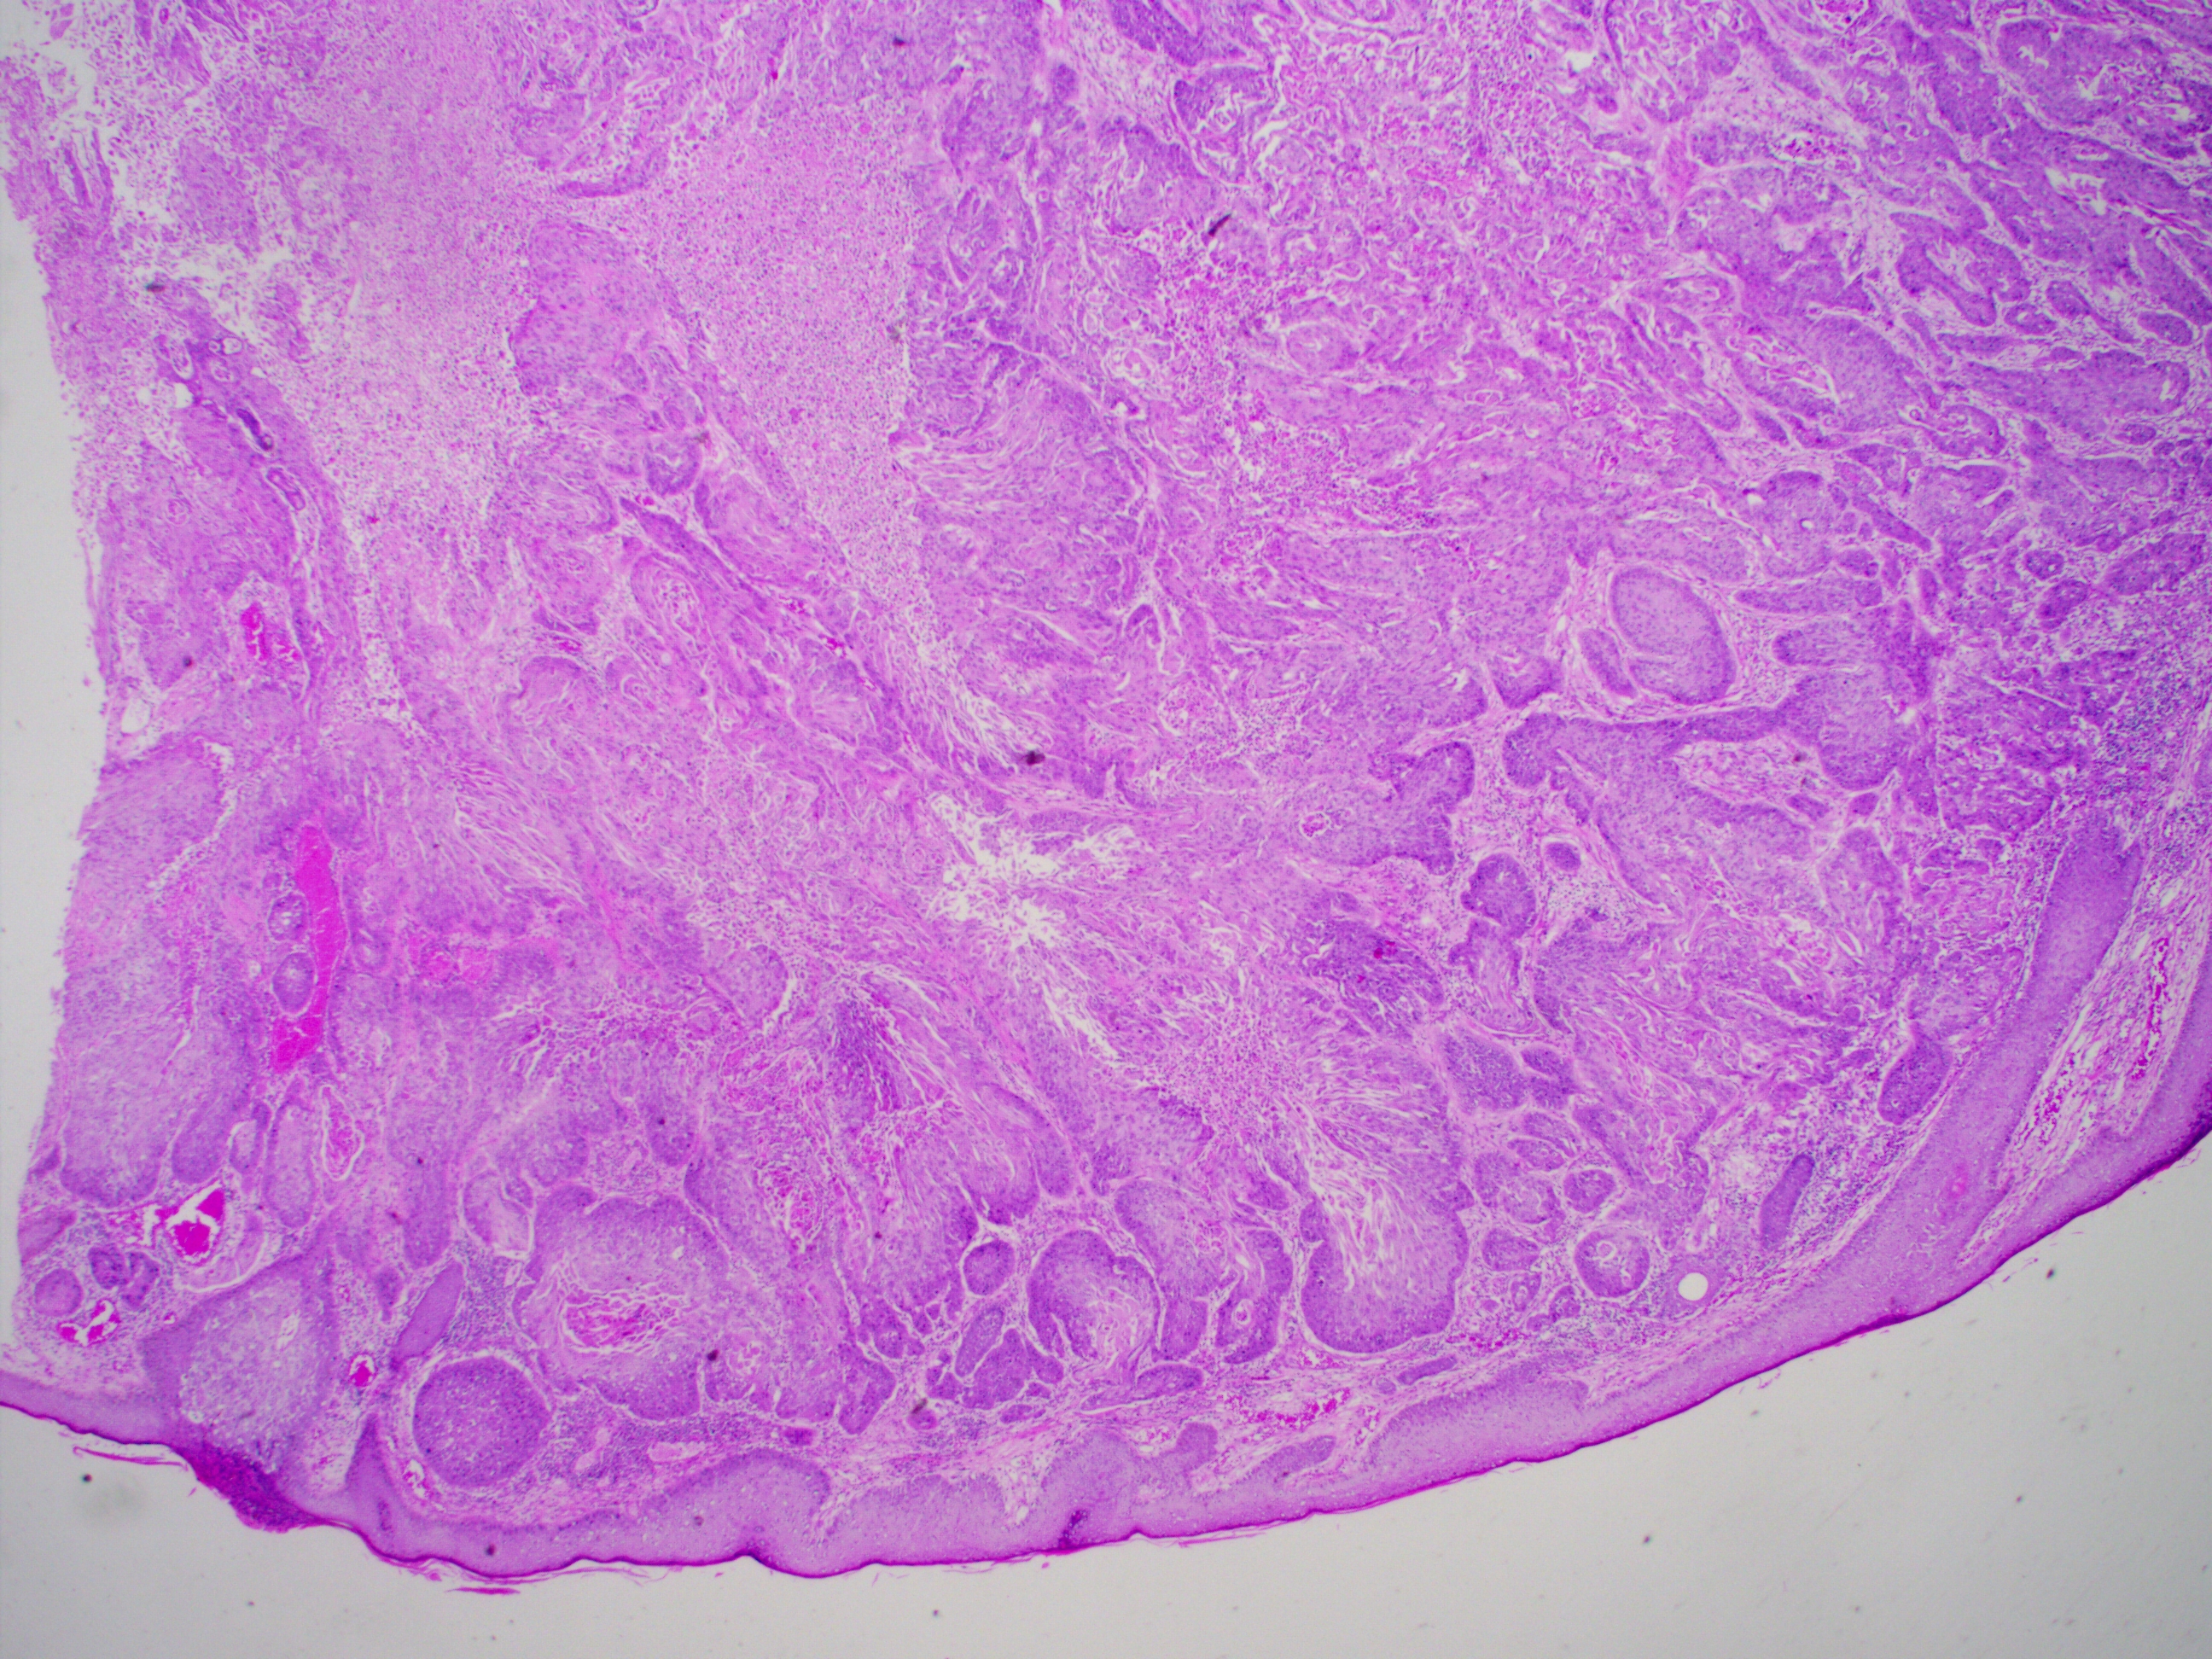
View 1: original magnification ×20.
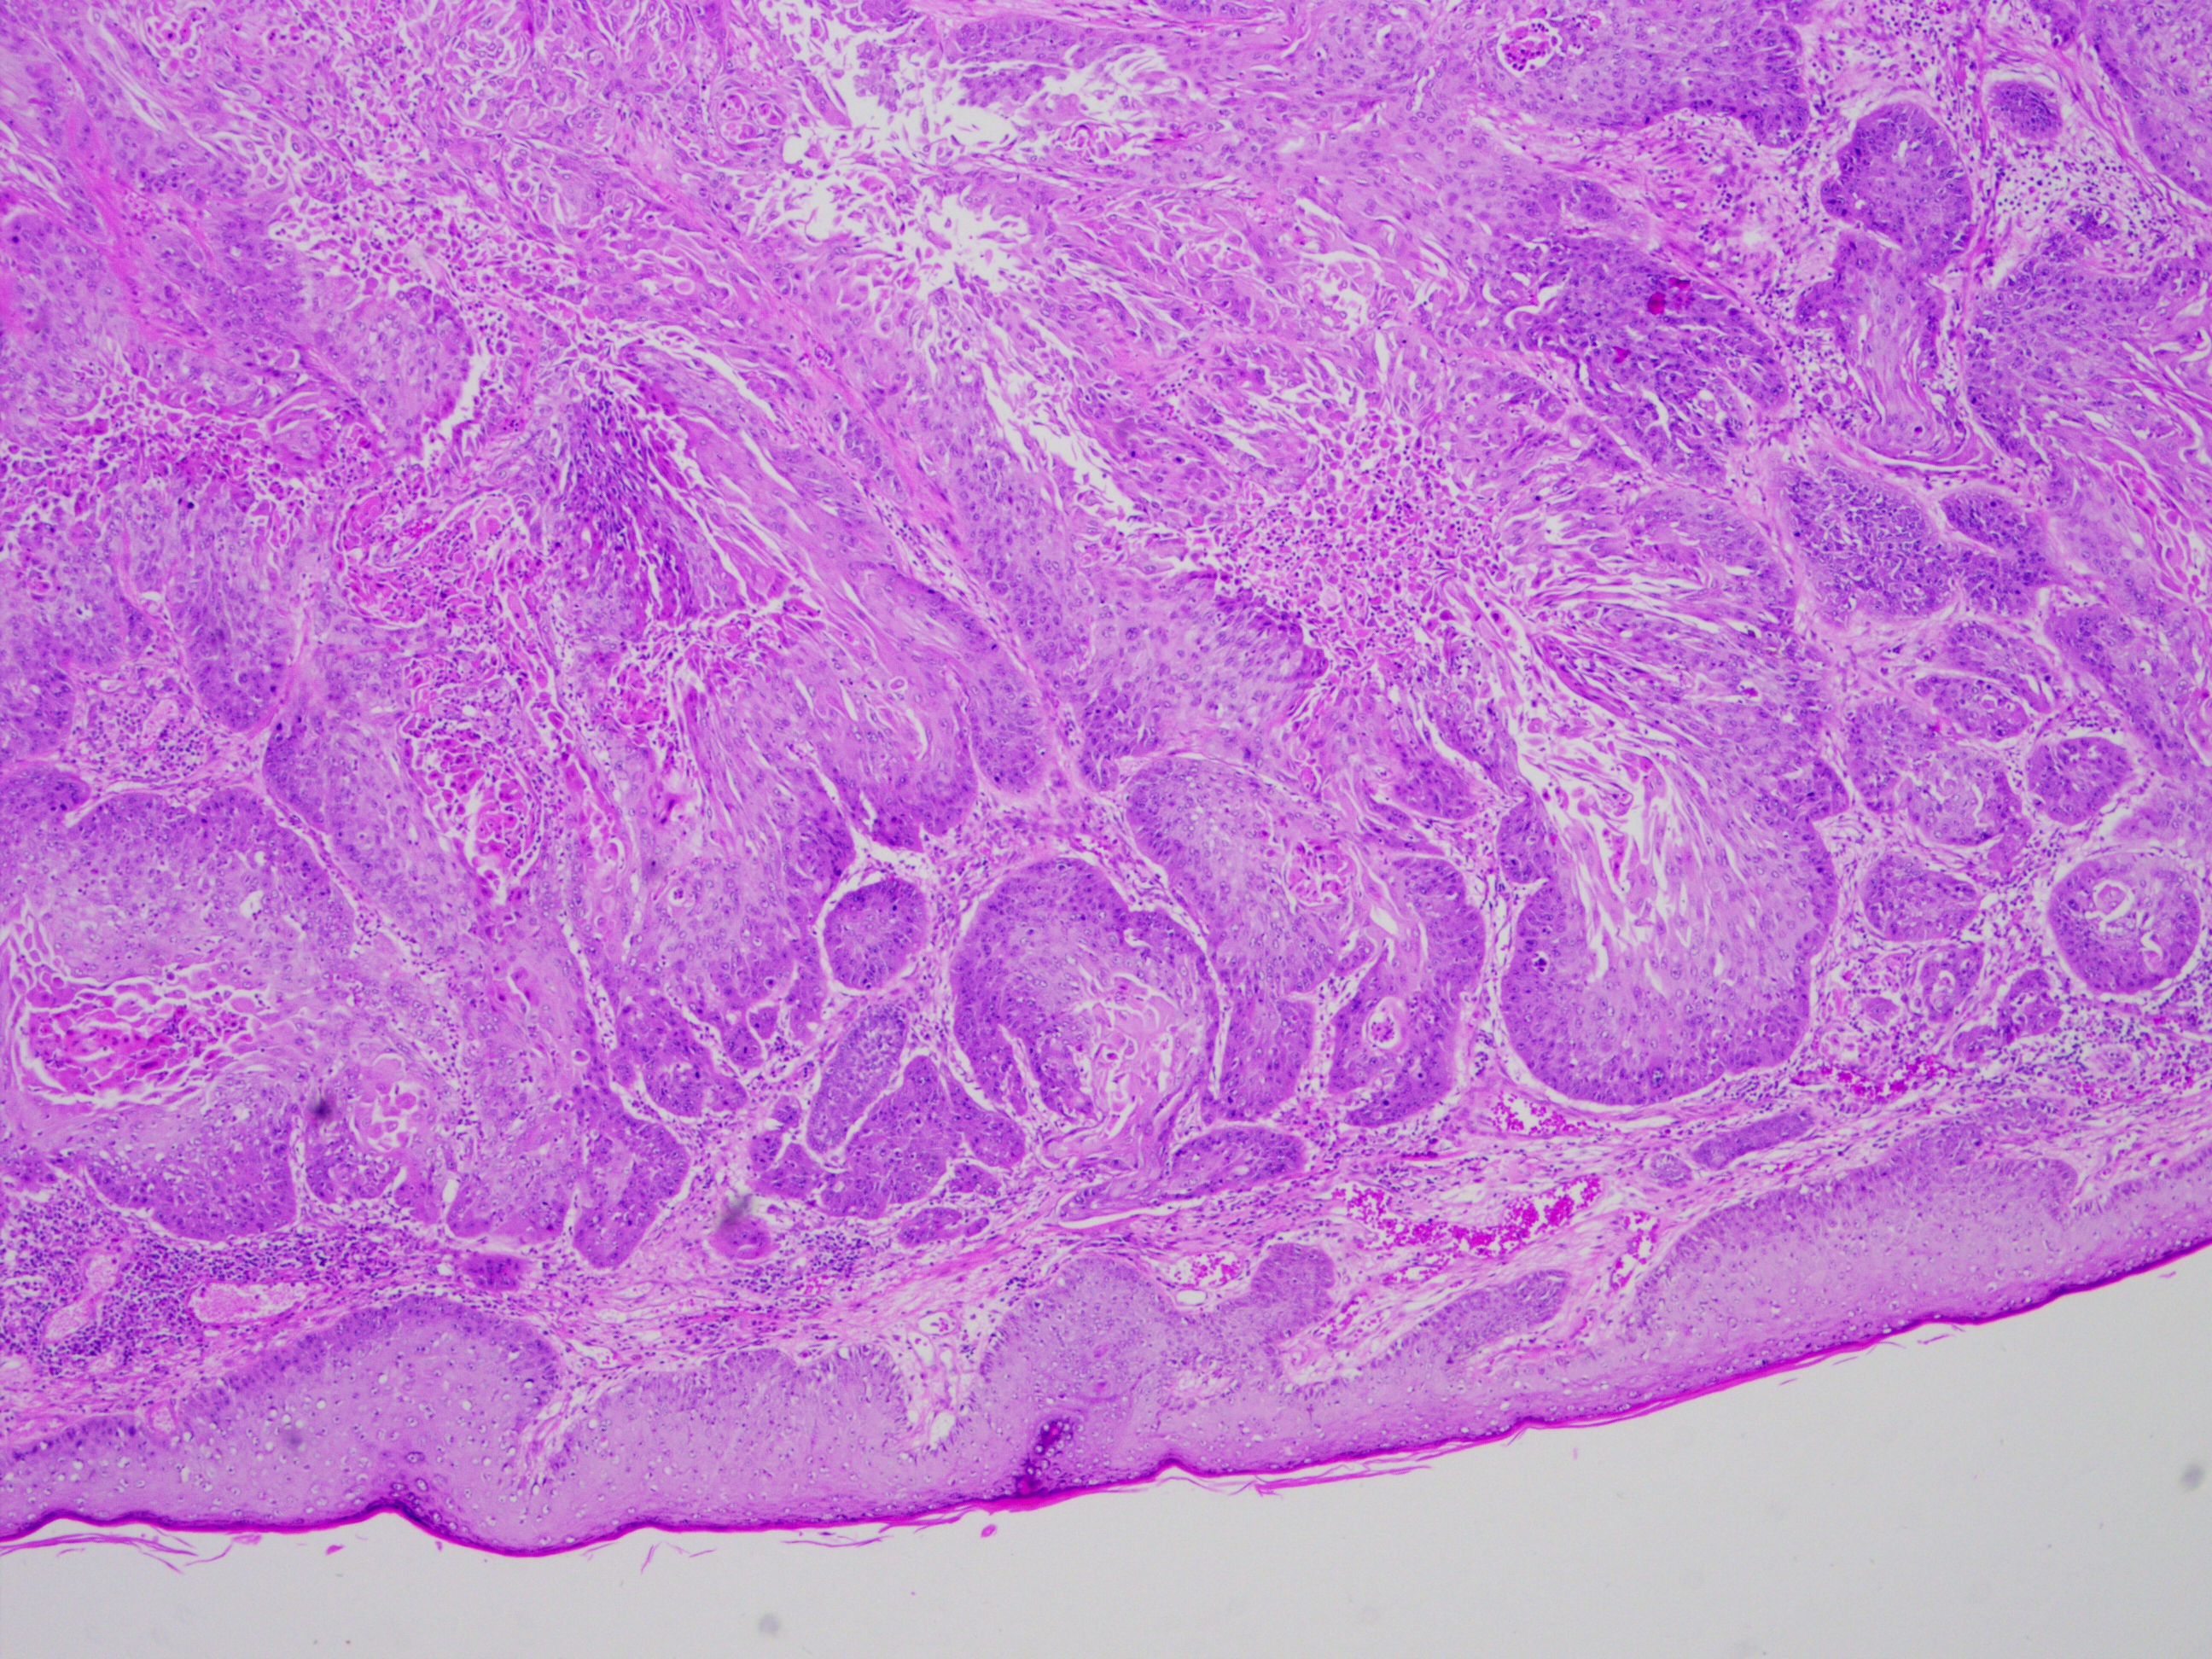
View 2: original magnification ×40.
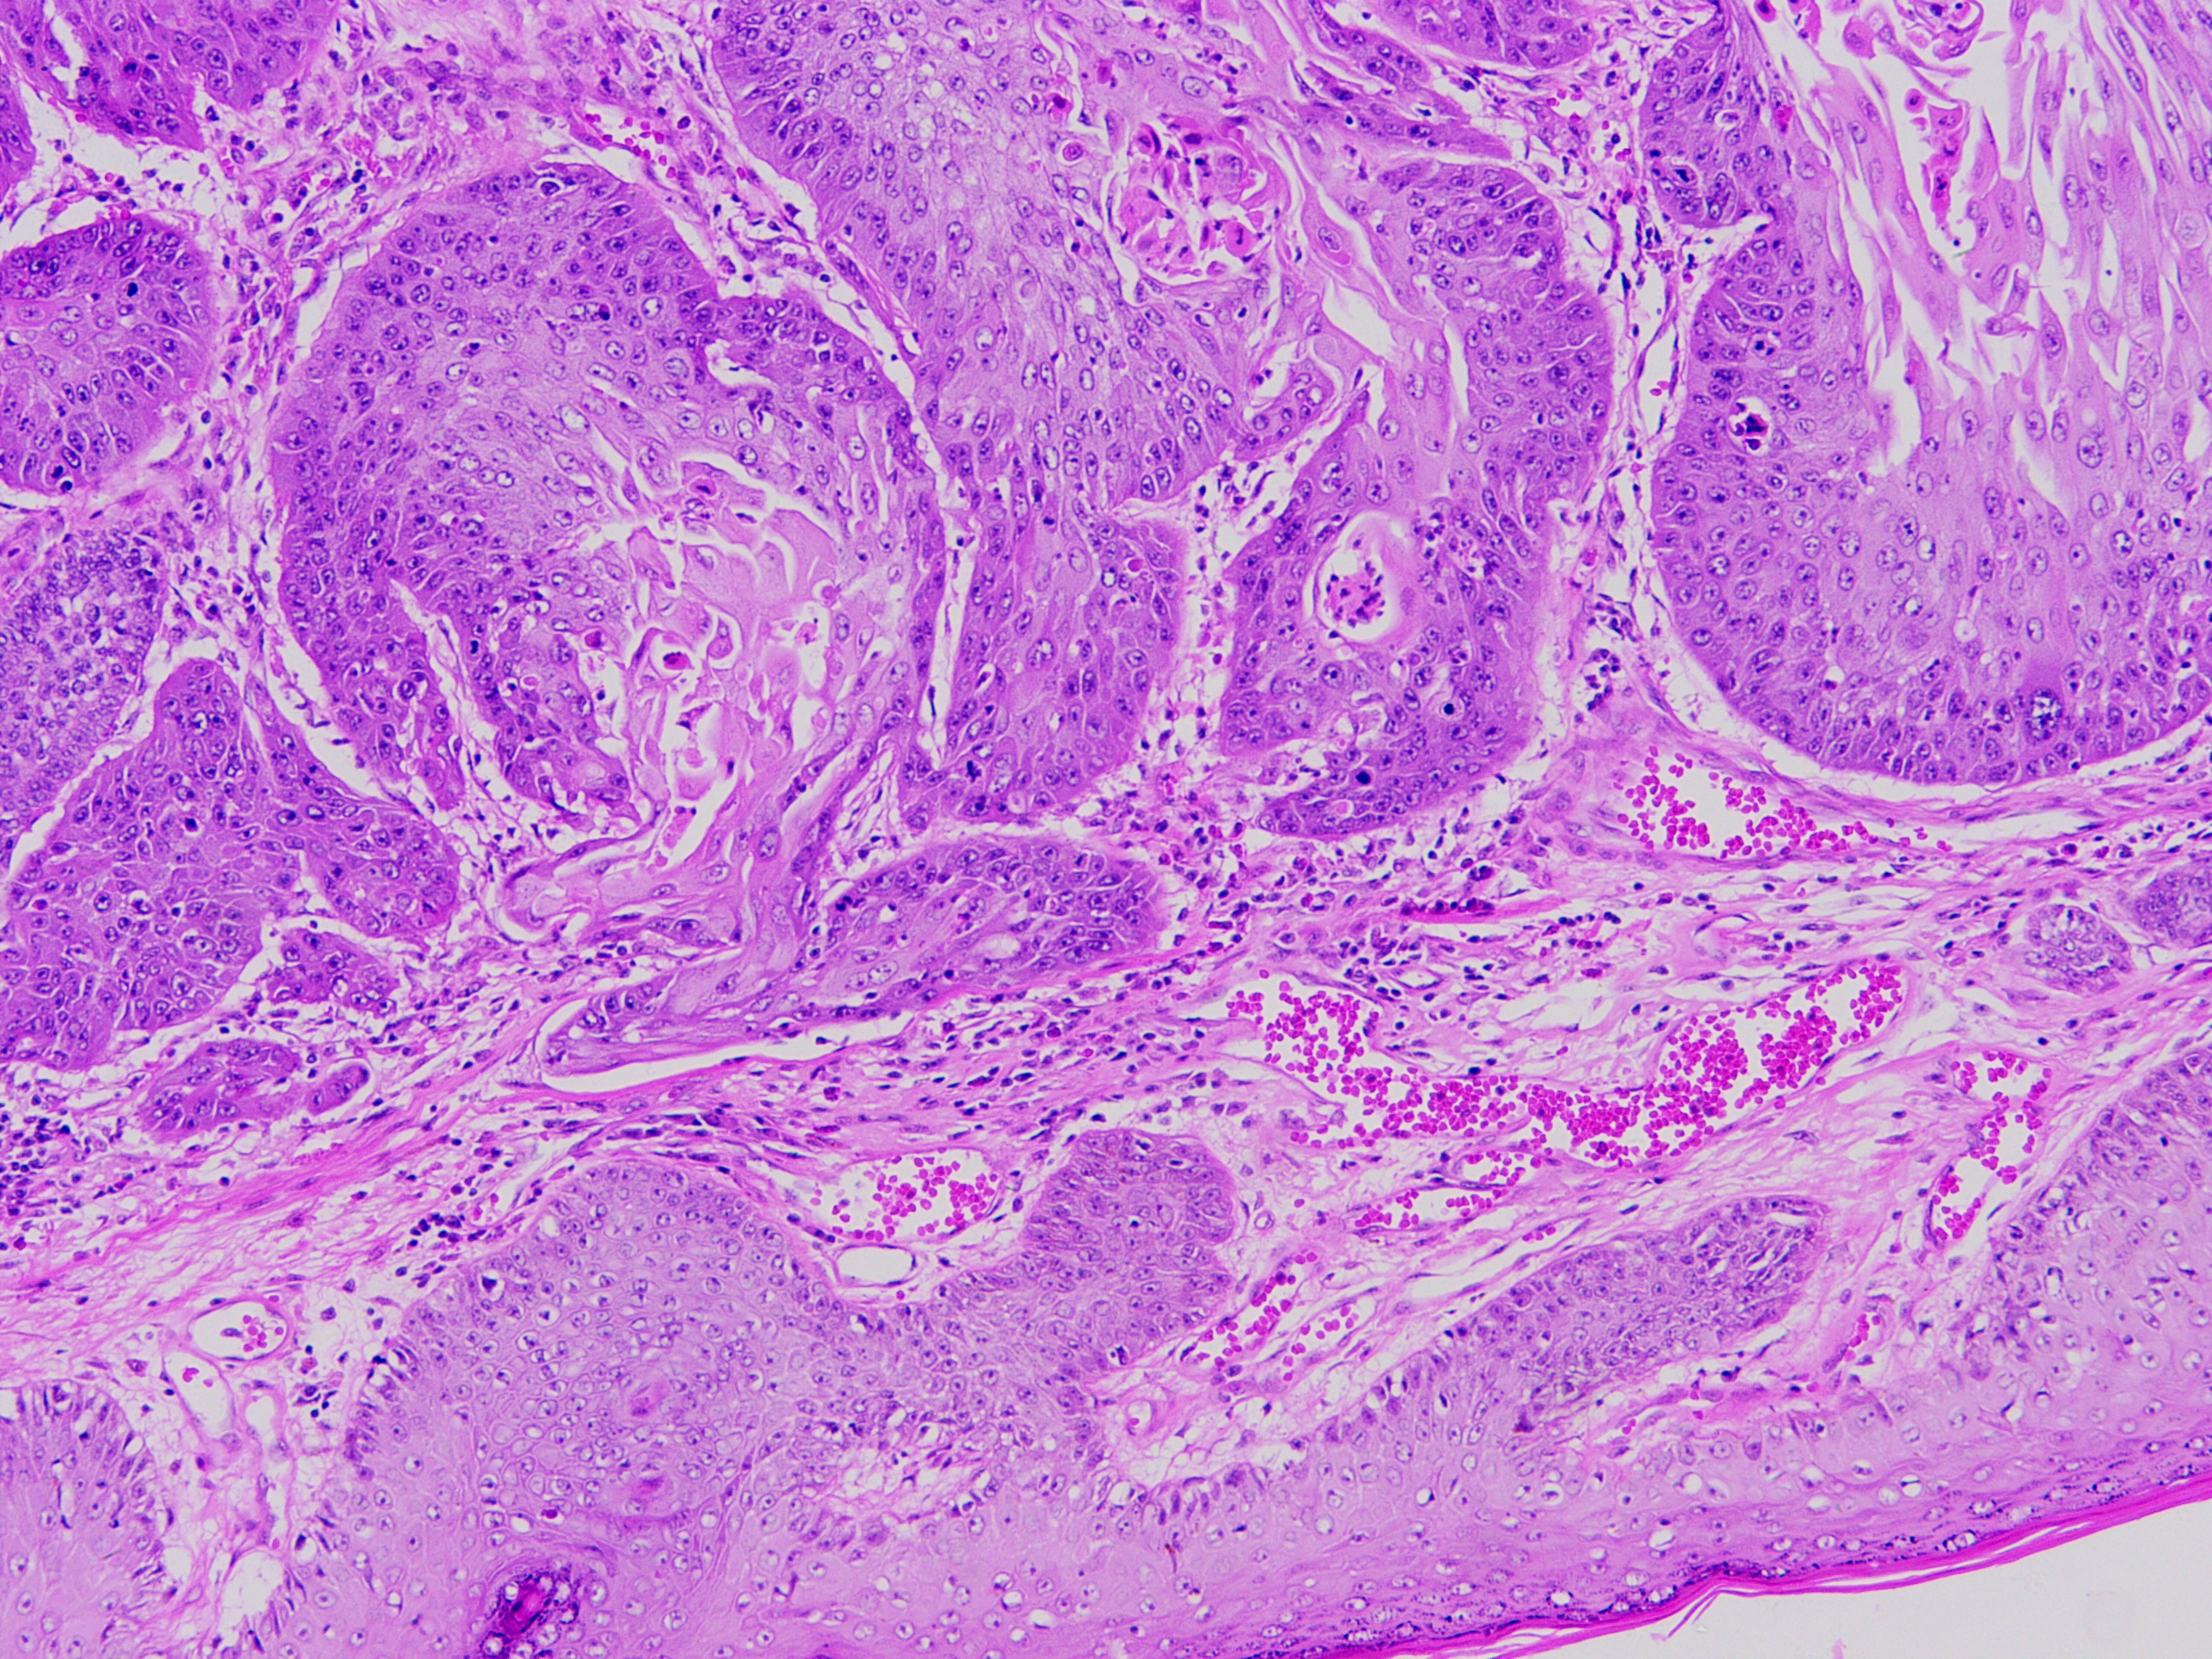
View 3: original magnification ×100.
Histology of a lesion of the buccal mucosa (H&E). The pathologist photographed the tumor.
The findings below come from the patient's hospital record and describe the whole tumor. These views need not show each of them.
{"diagnosis": "squamous cell carcinoma", "differentiation": "moderately differentiated", "recorded_in_chart": {"vascular_invasion": true, "perineural_invasion": true, "lymph_node_metastasis": true, "resection_margin": "negative"}}